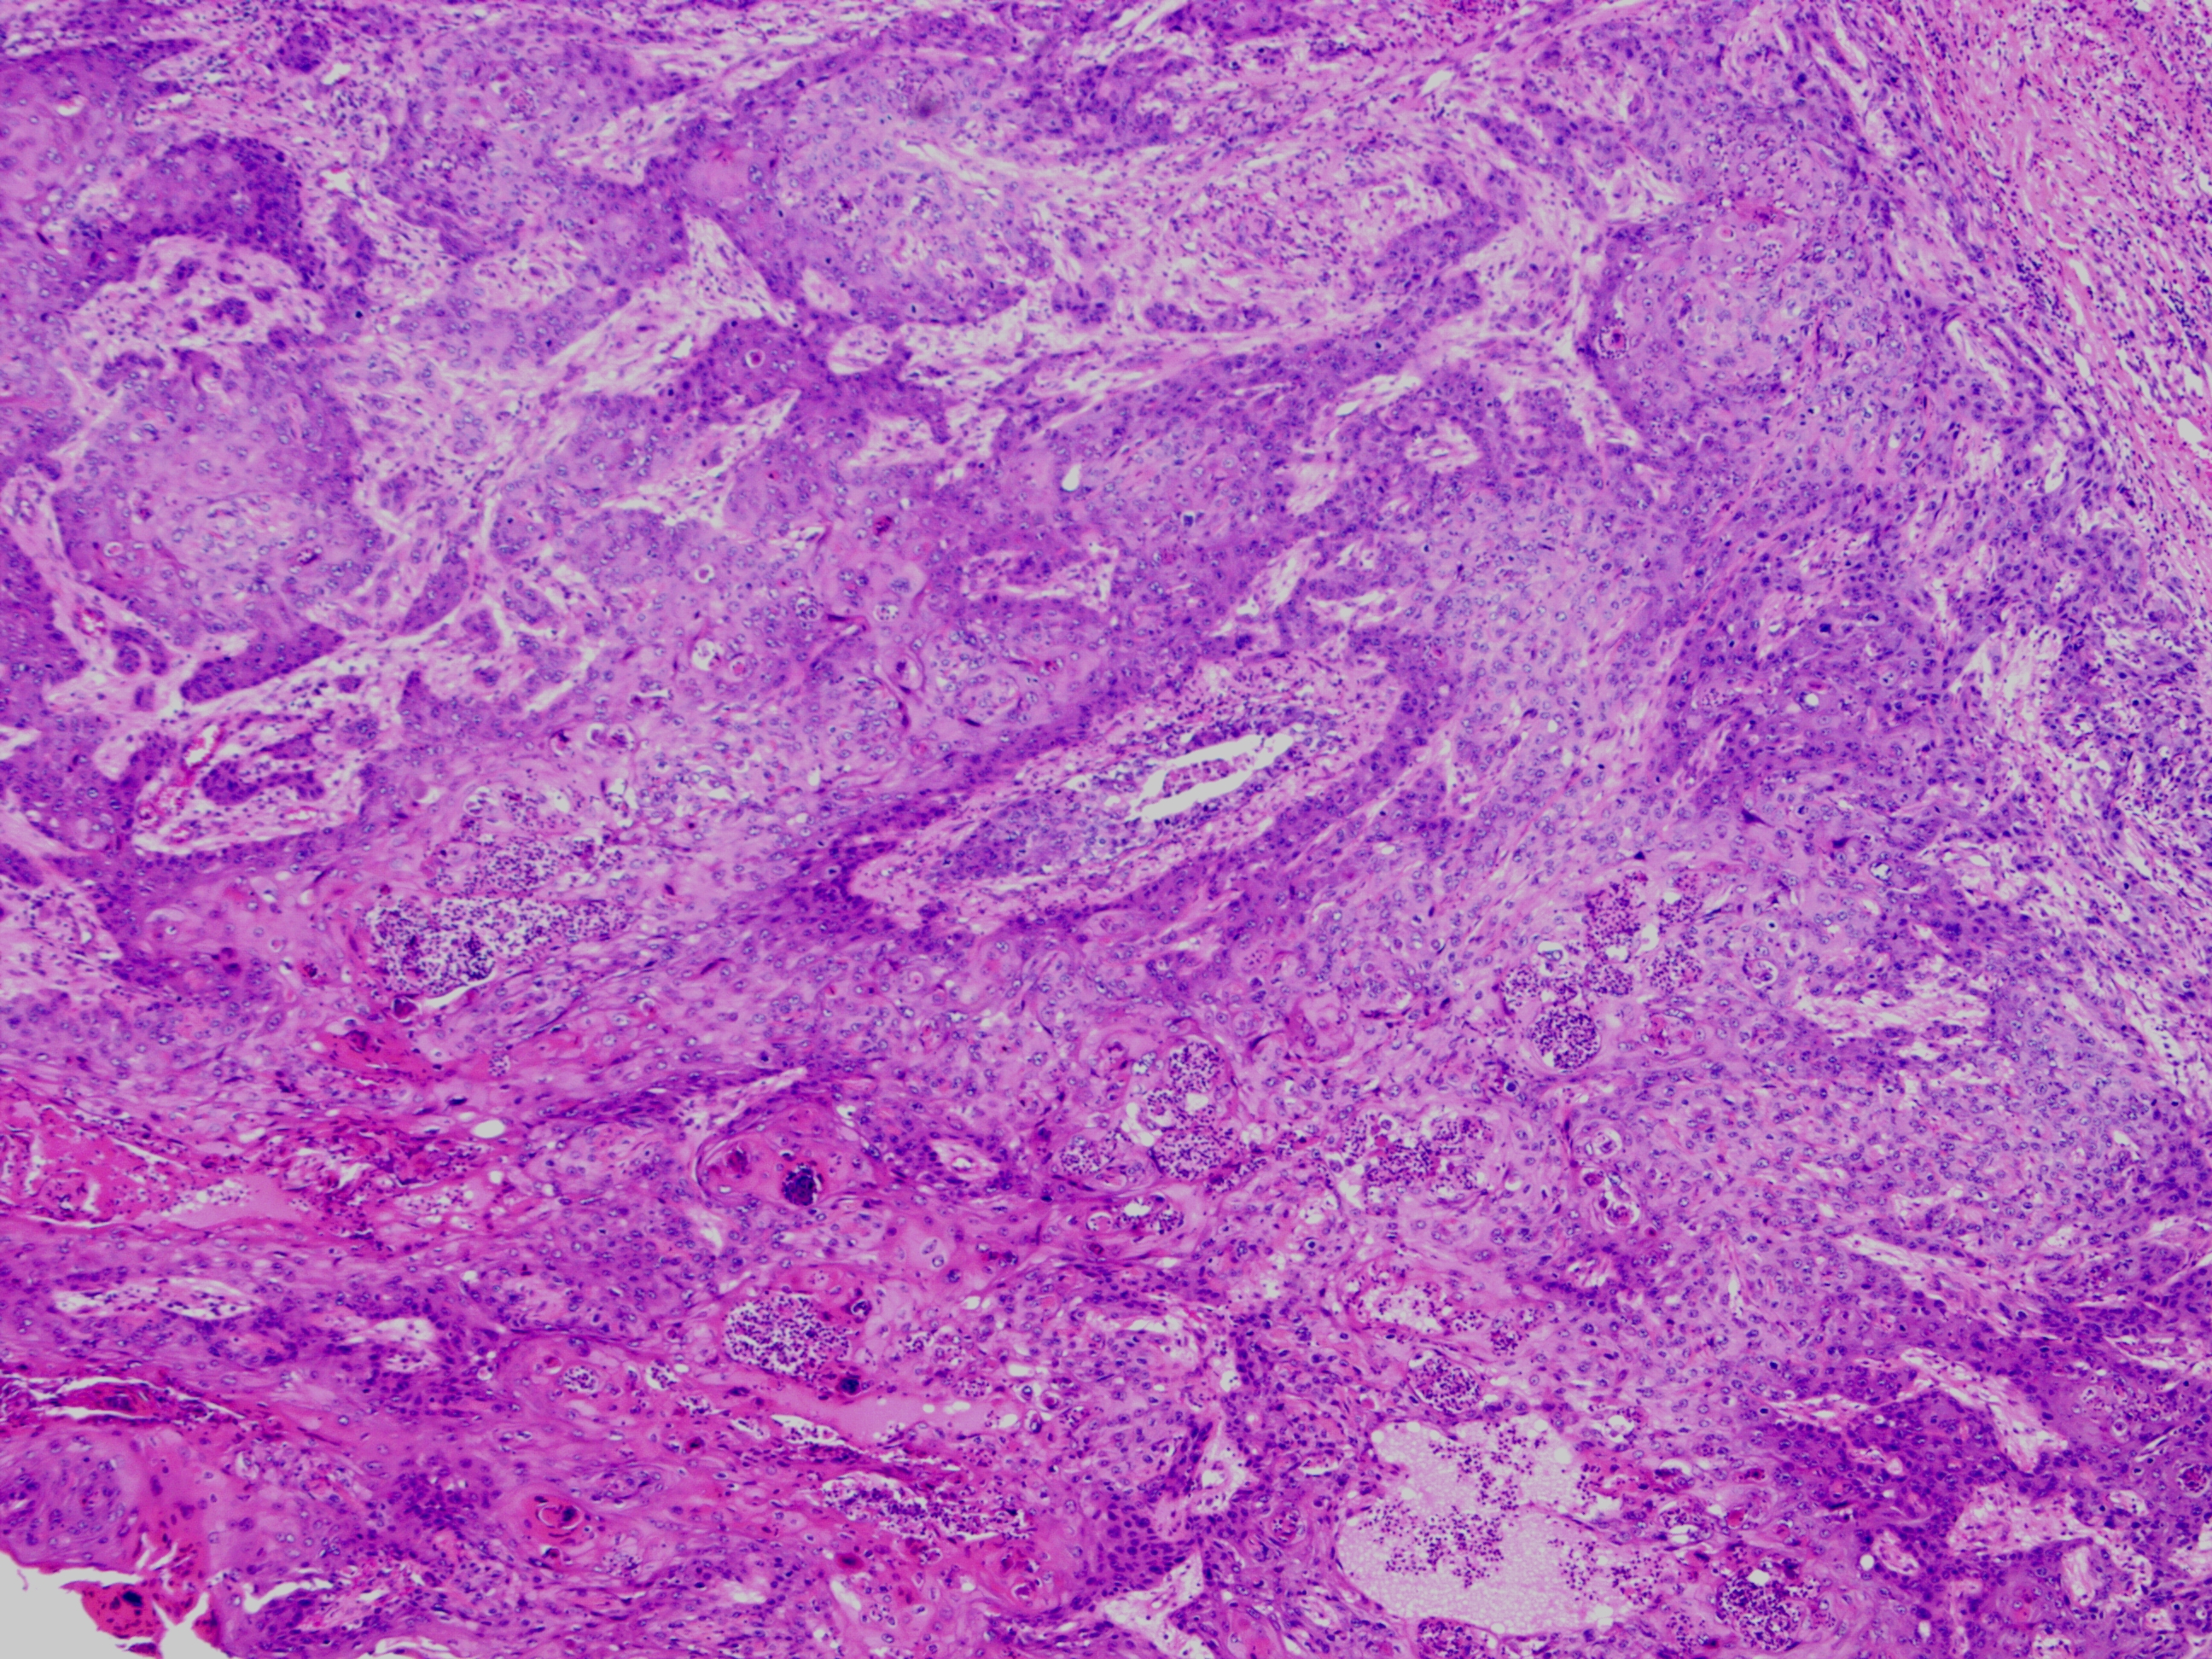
Image 1: H&E stain, original magnification ×40.
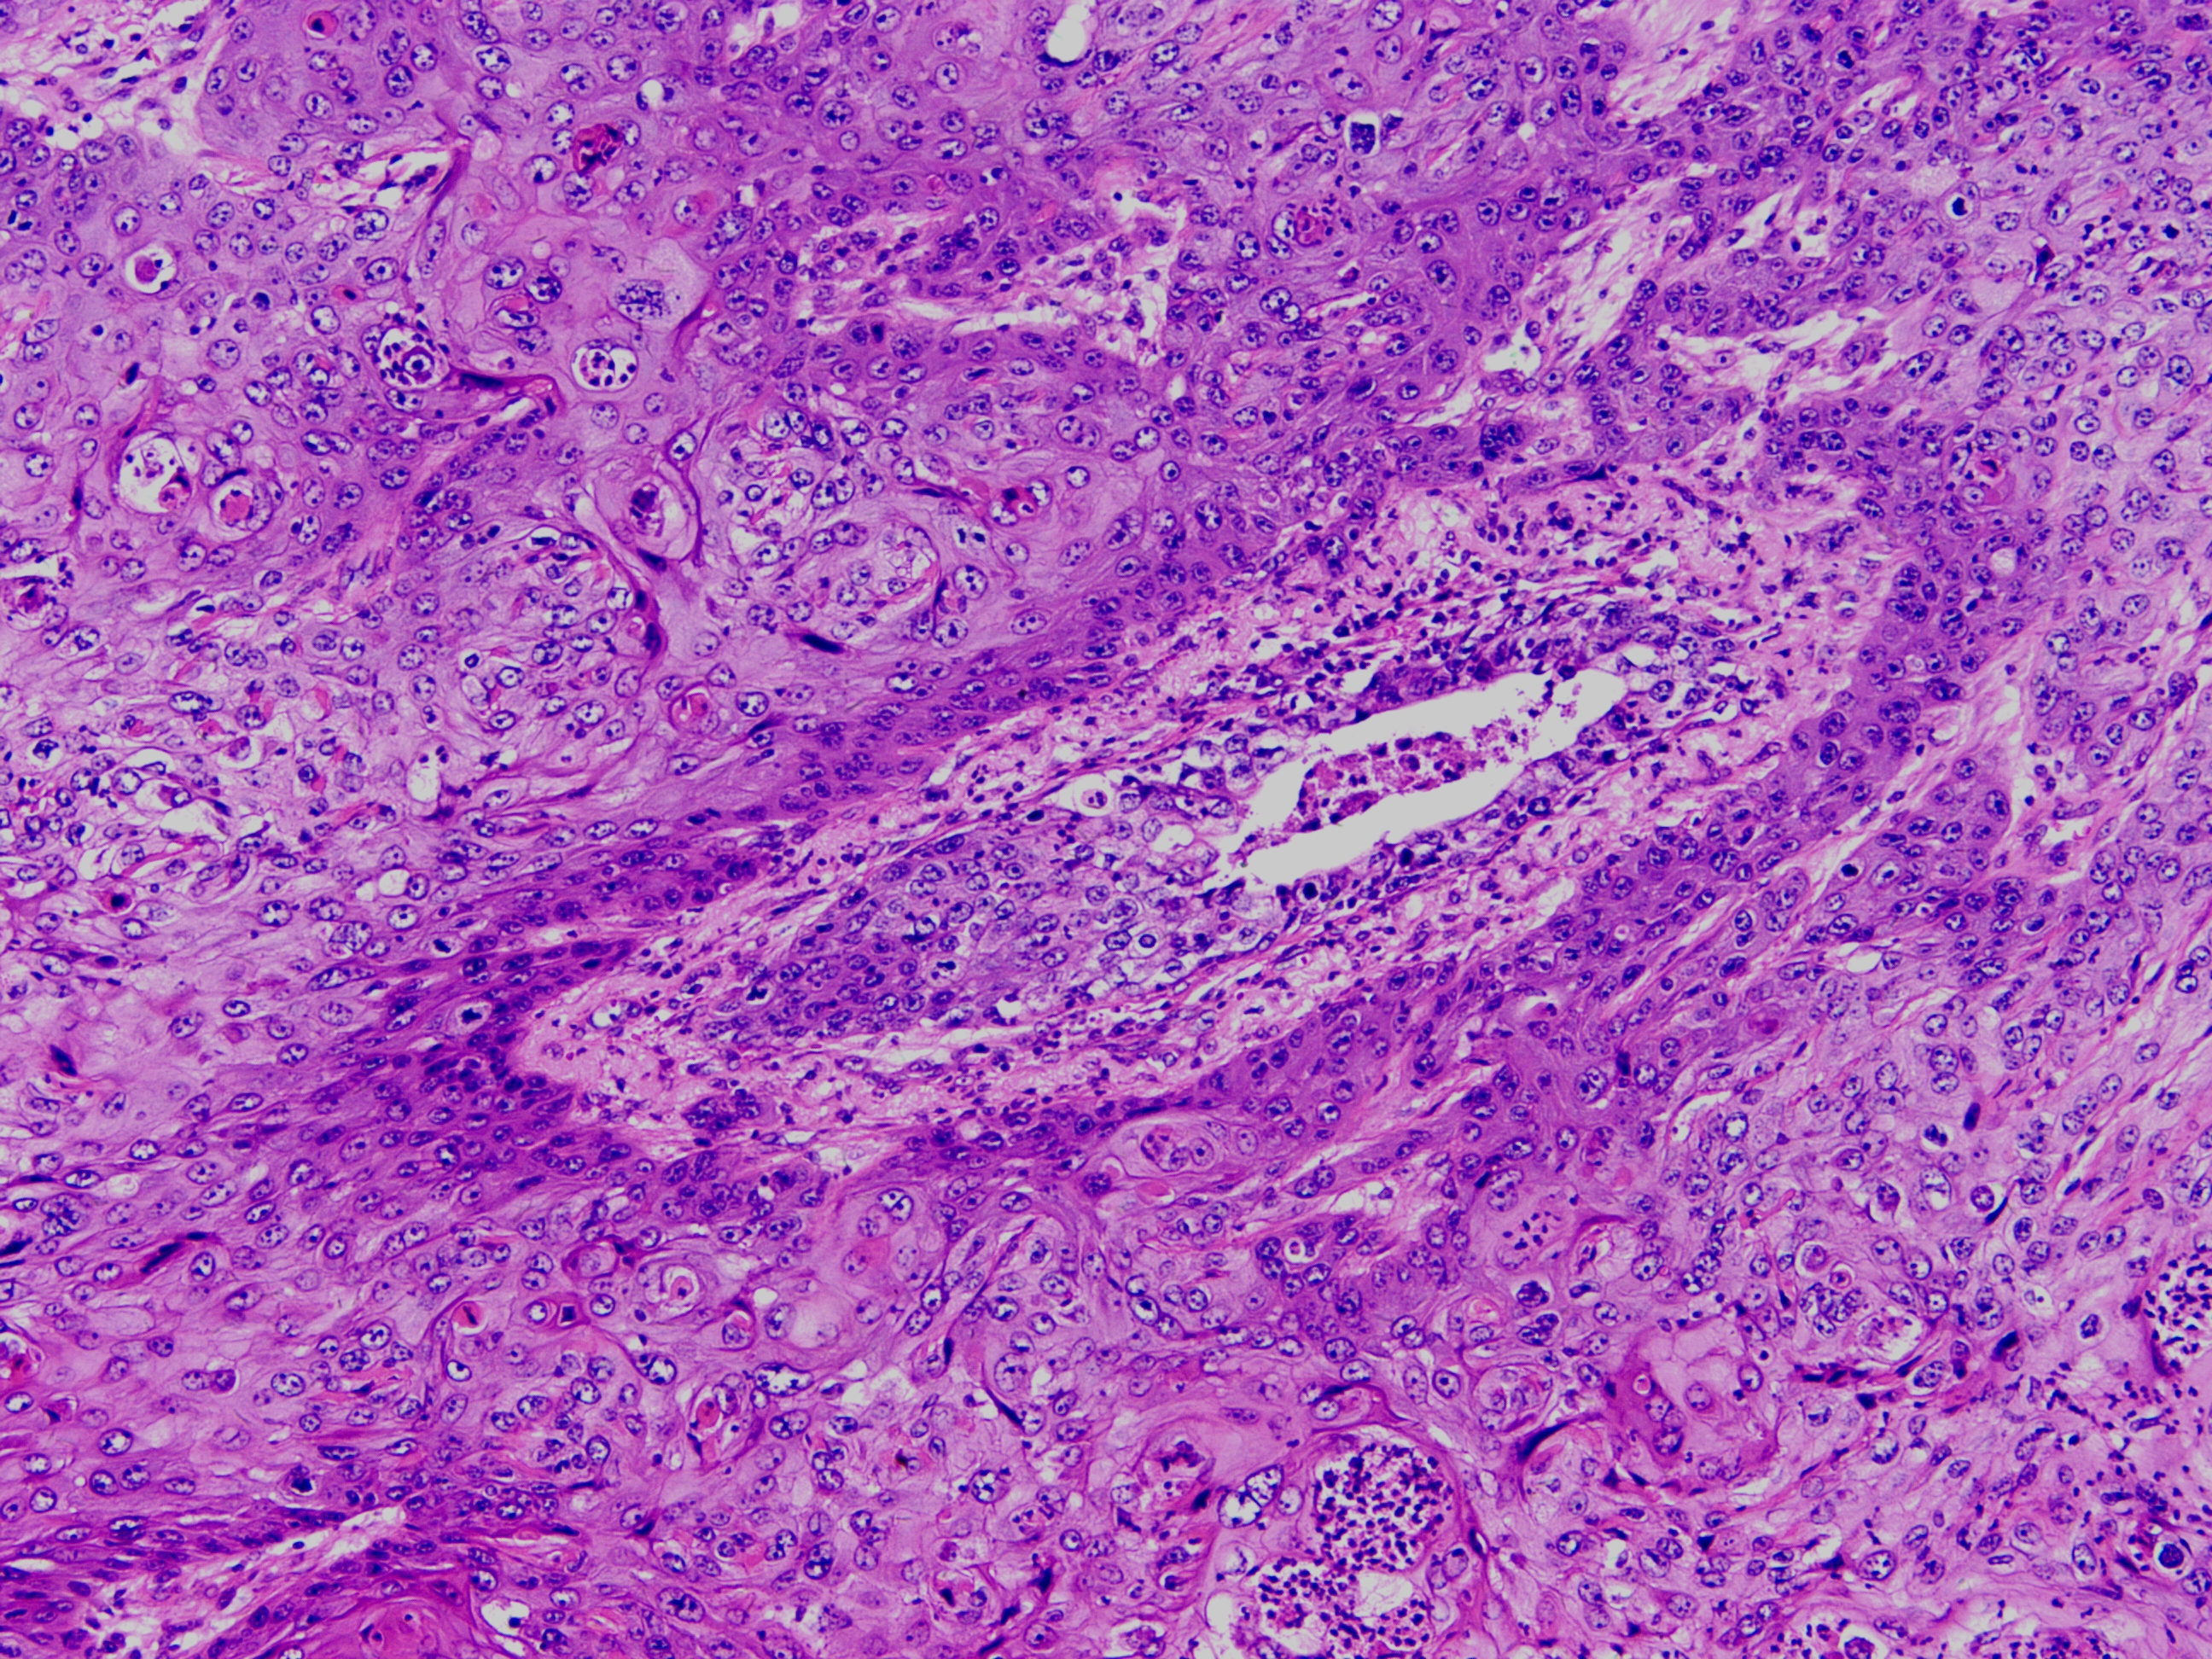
Image 2: H&E stain, original magnification ×100.
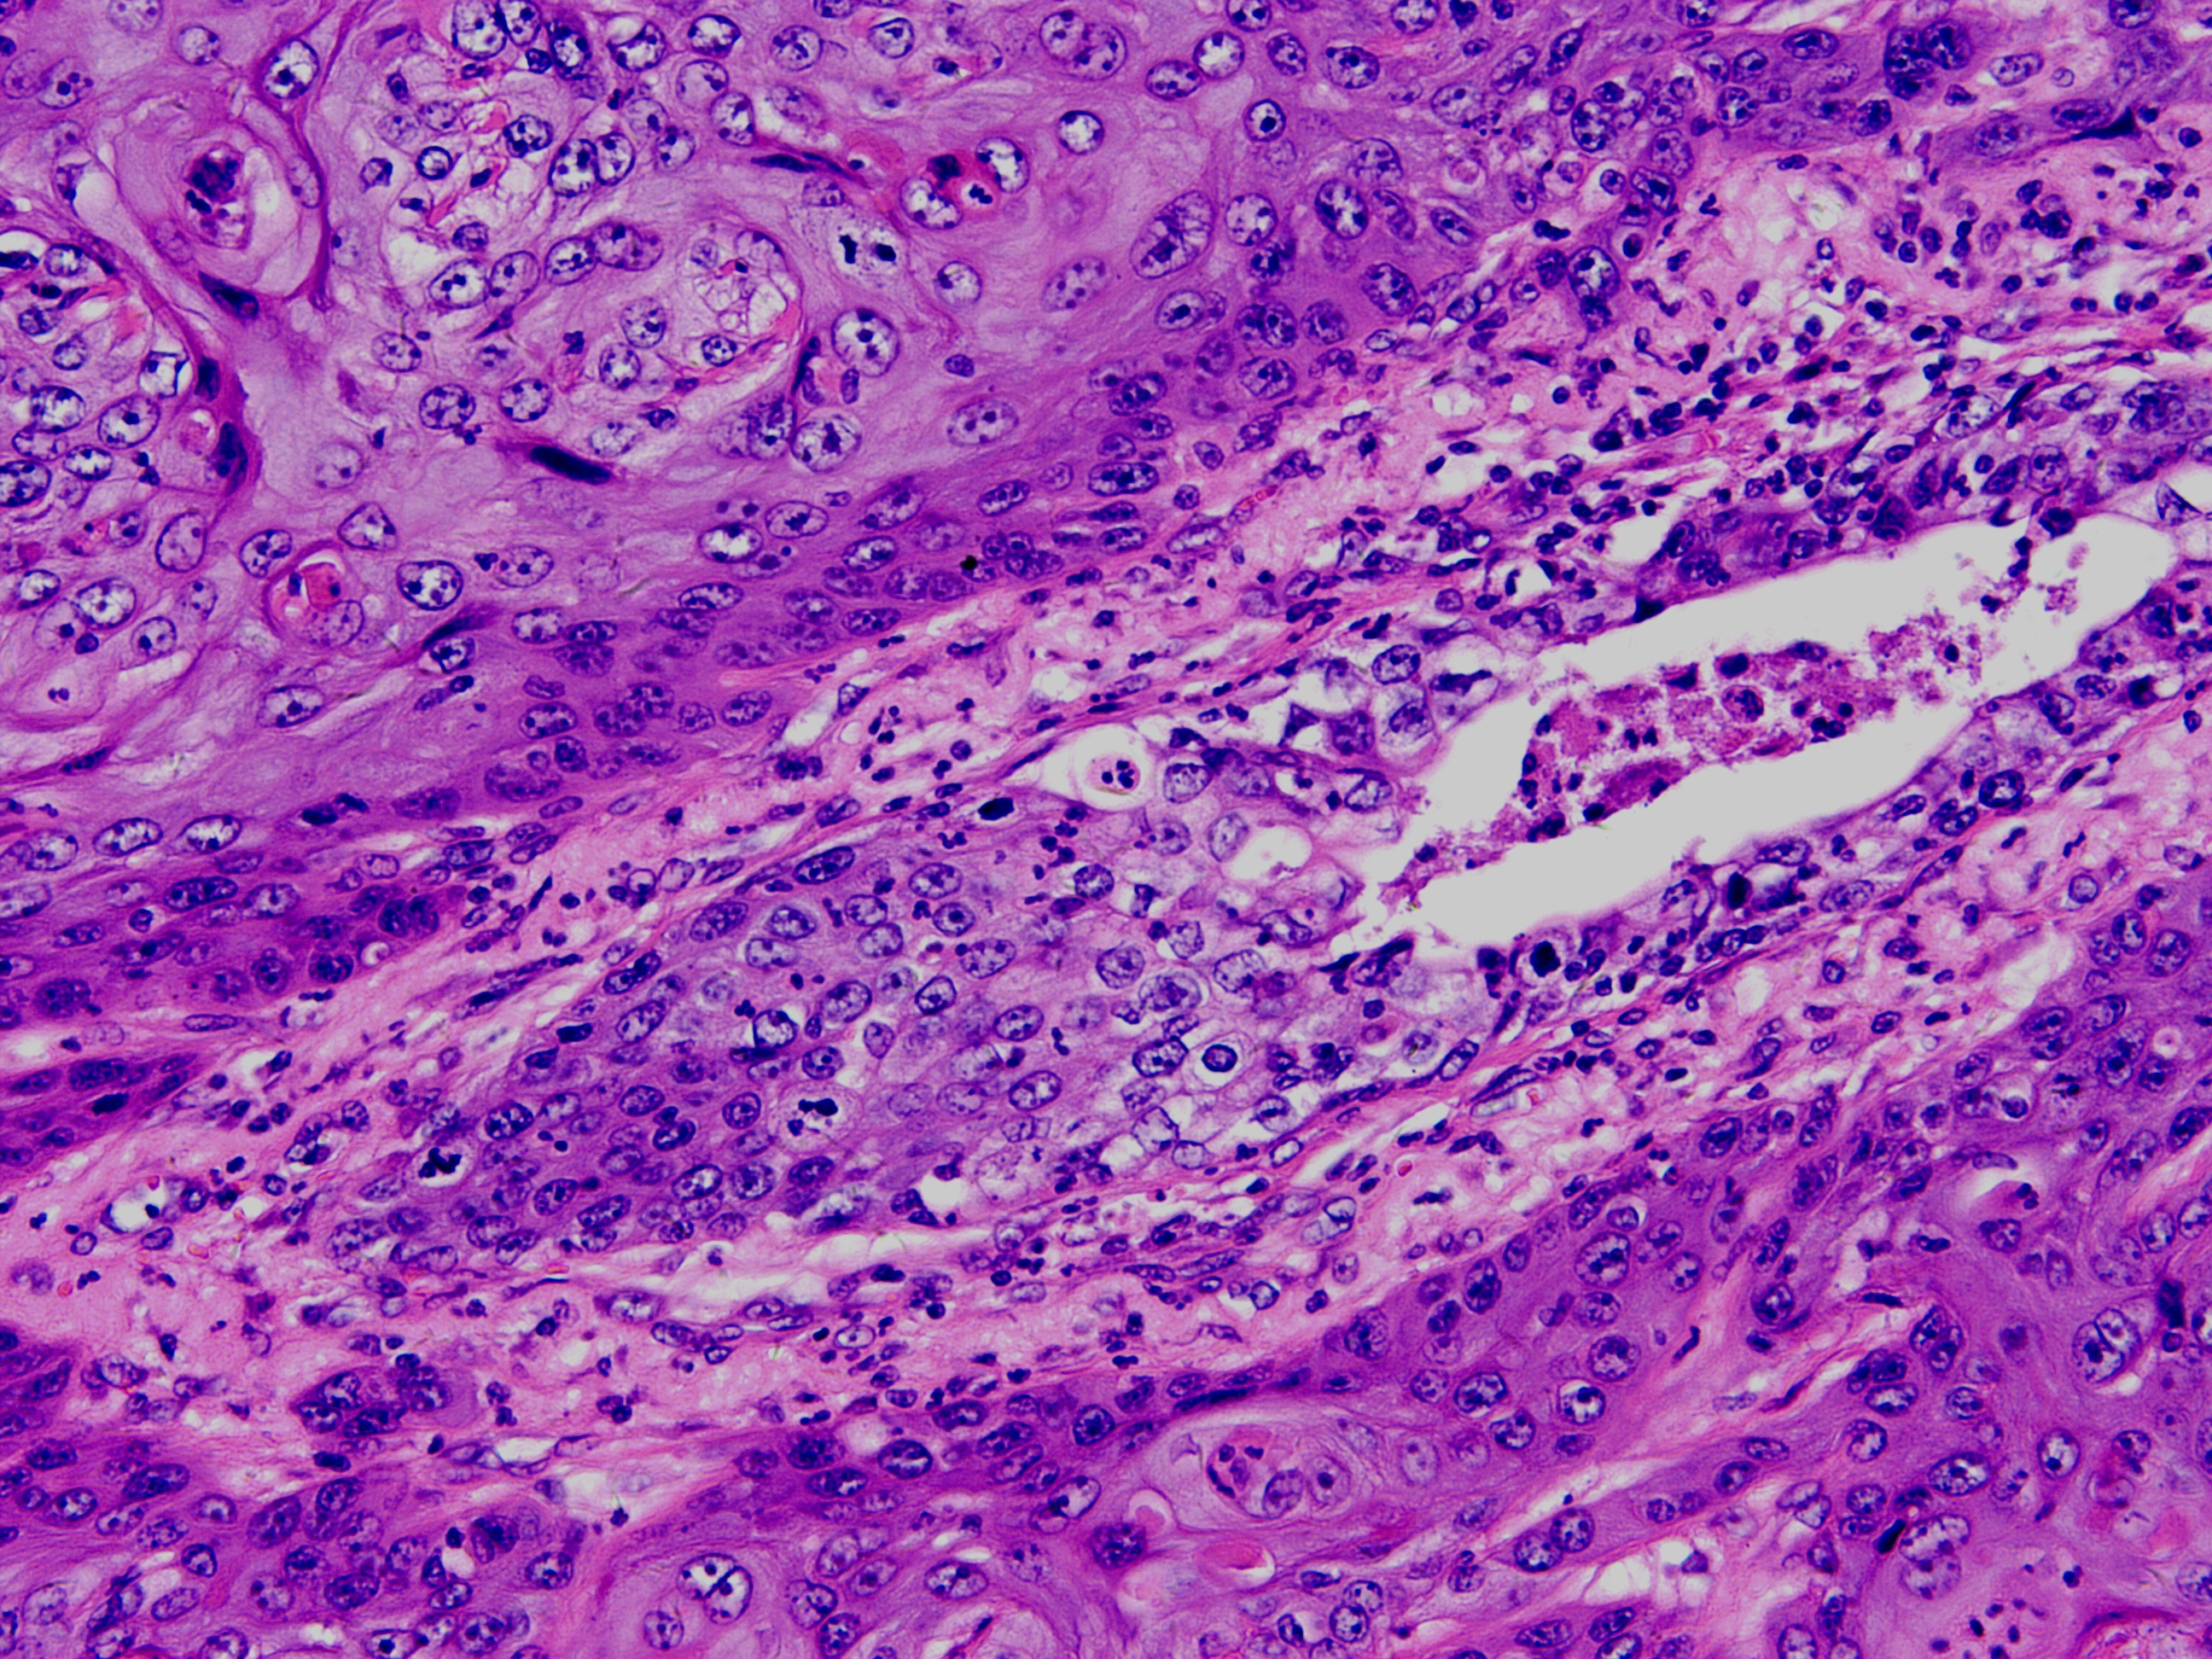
Image 3: H&E stain, original magnification ×200.
Histology of a lesion of the gingiva or jaw (H&E). The pathologist photographed the central part of the tumor.
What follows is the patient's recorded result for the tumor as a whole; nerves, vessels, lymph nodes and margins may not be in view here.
Diagnosis: squamous cell carcinoma
Histologic grade: moderately differentiated
Perineural invasion (PNI): present
Intravascular tumor emboli: not recorded
Regional lymph node metastasis: not recorded
Resection margin: negative